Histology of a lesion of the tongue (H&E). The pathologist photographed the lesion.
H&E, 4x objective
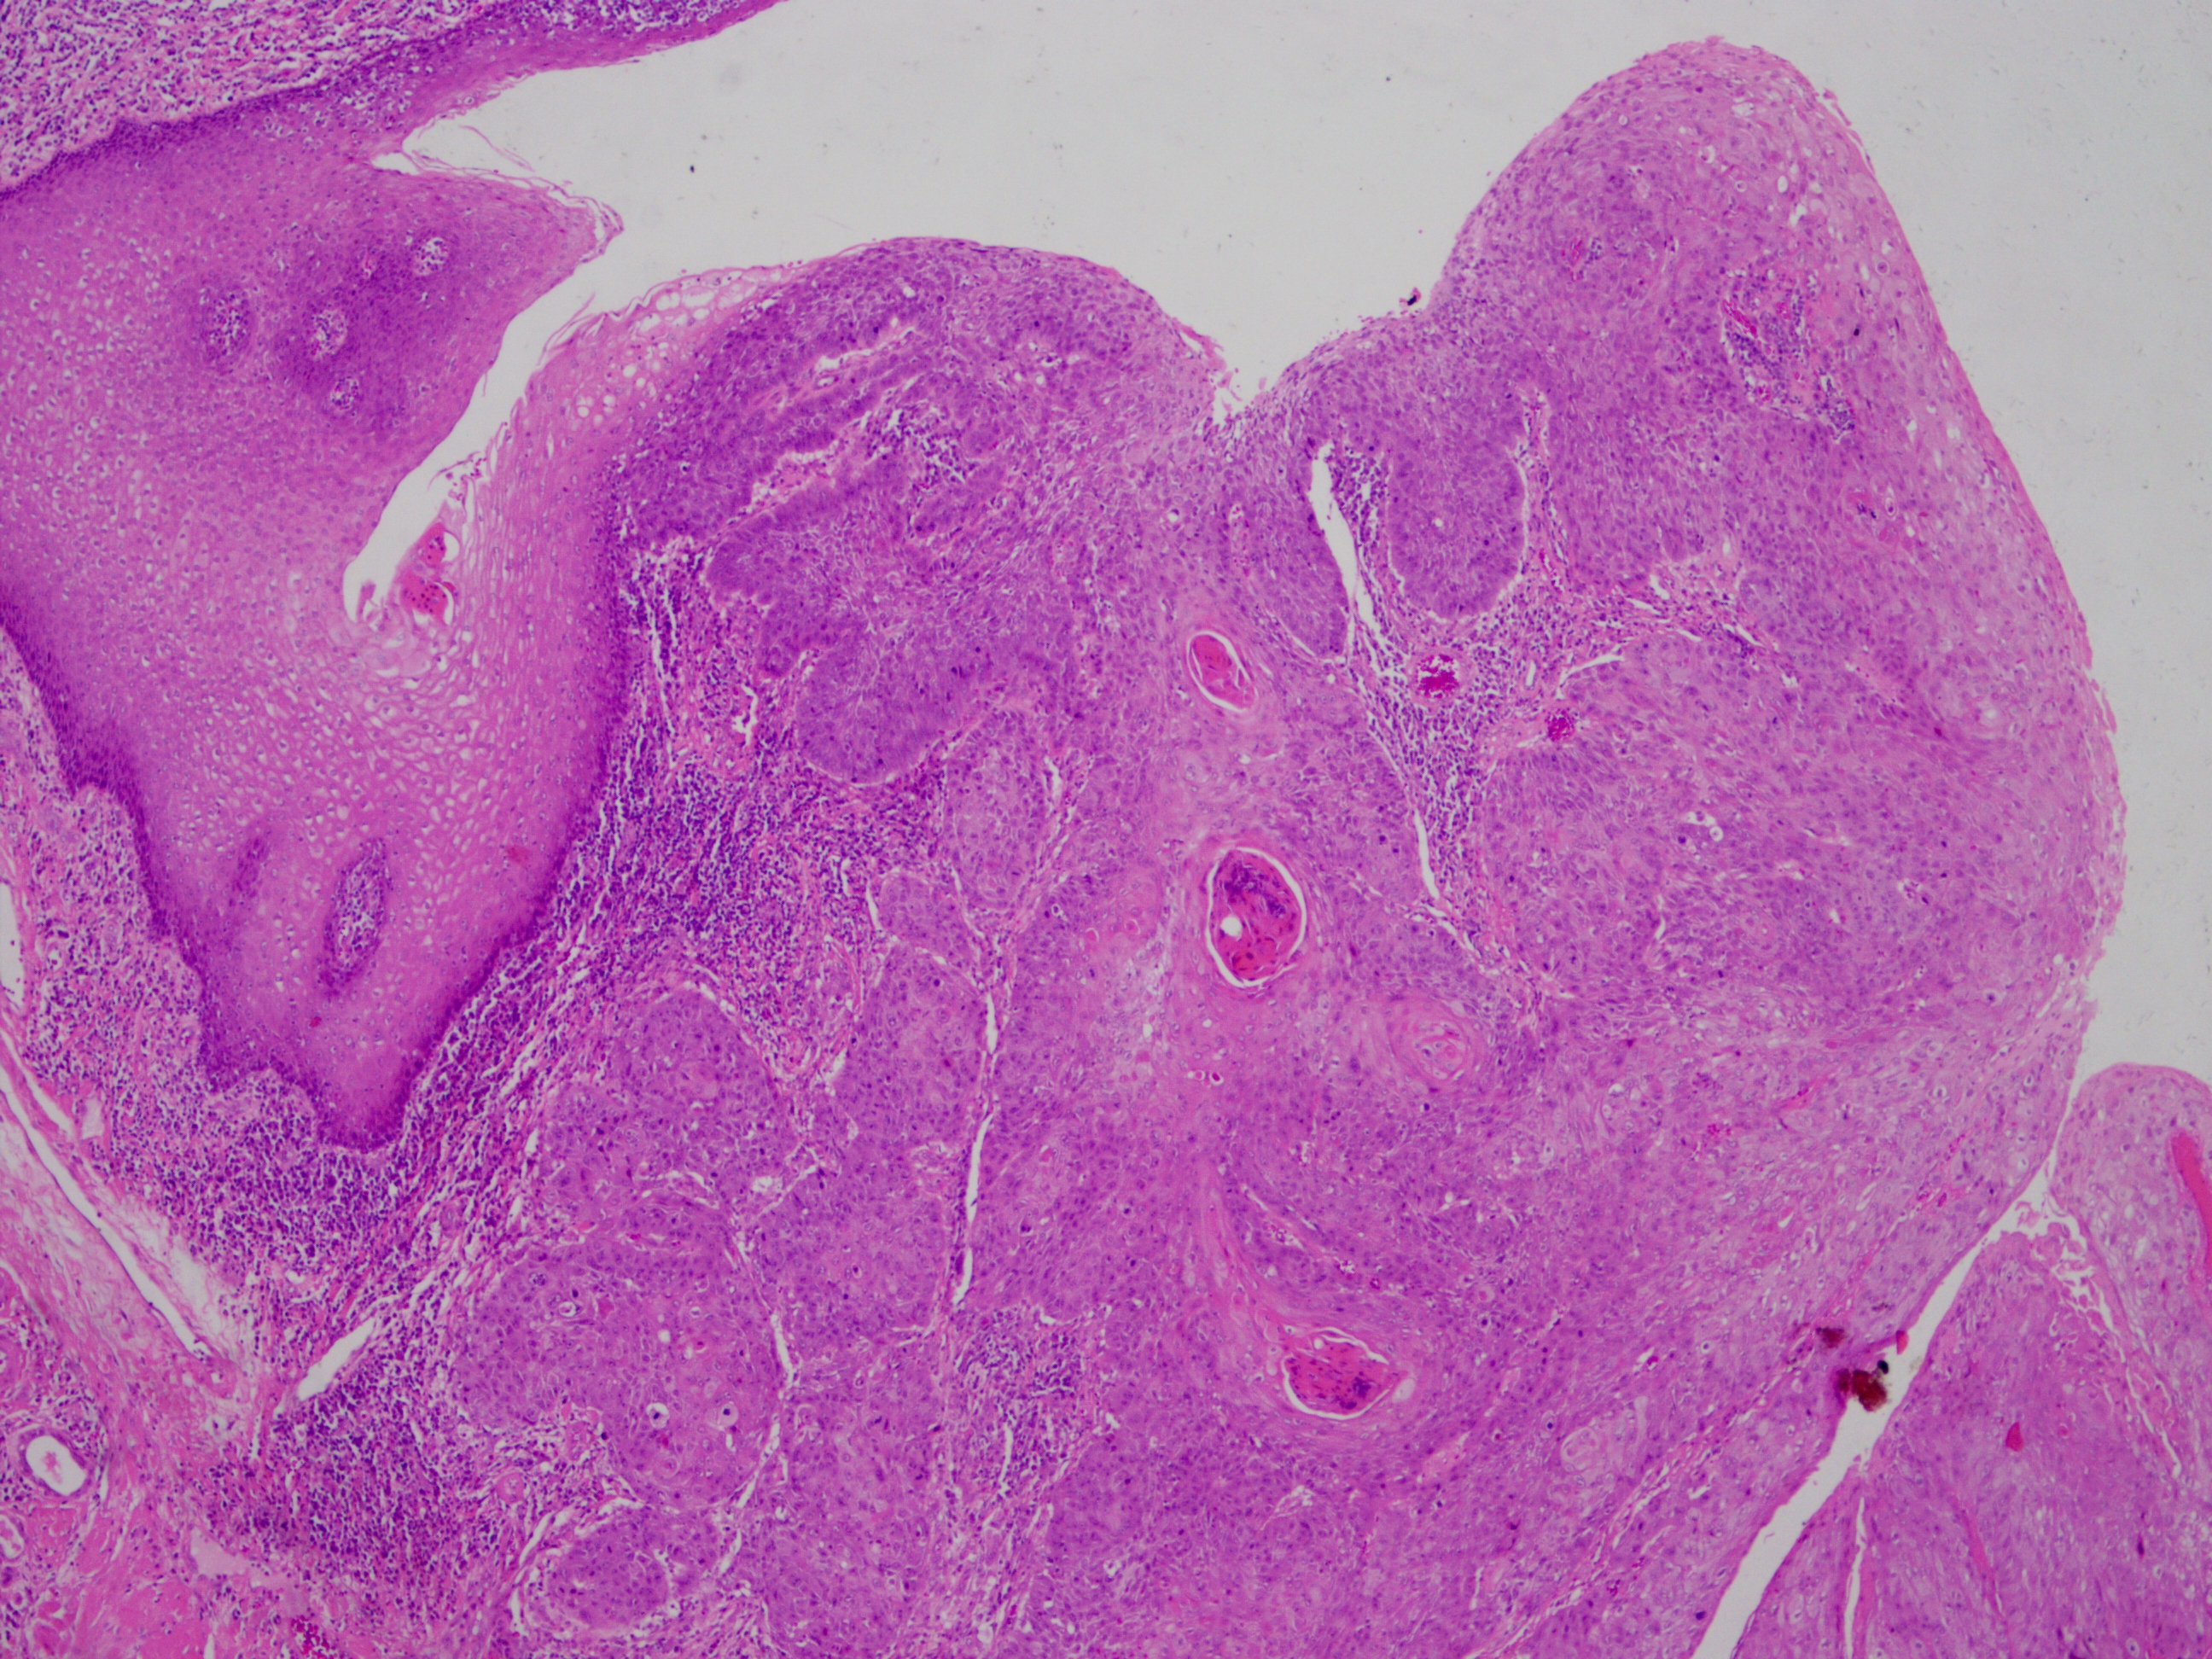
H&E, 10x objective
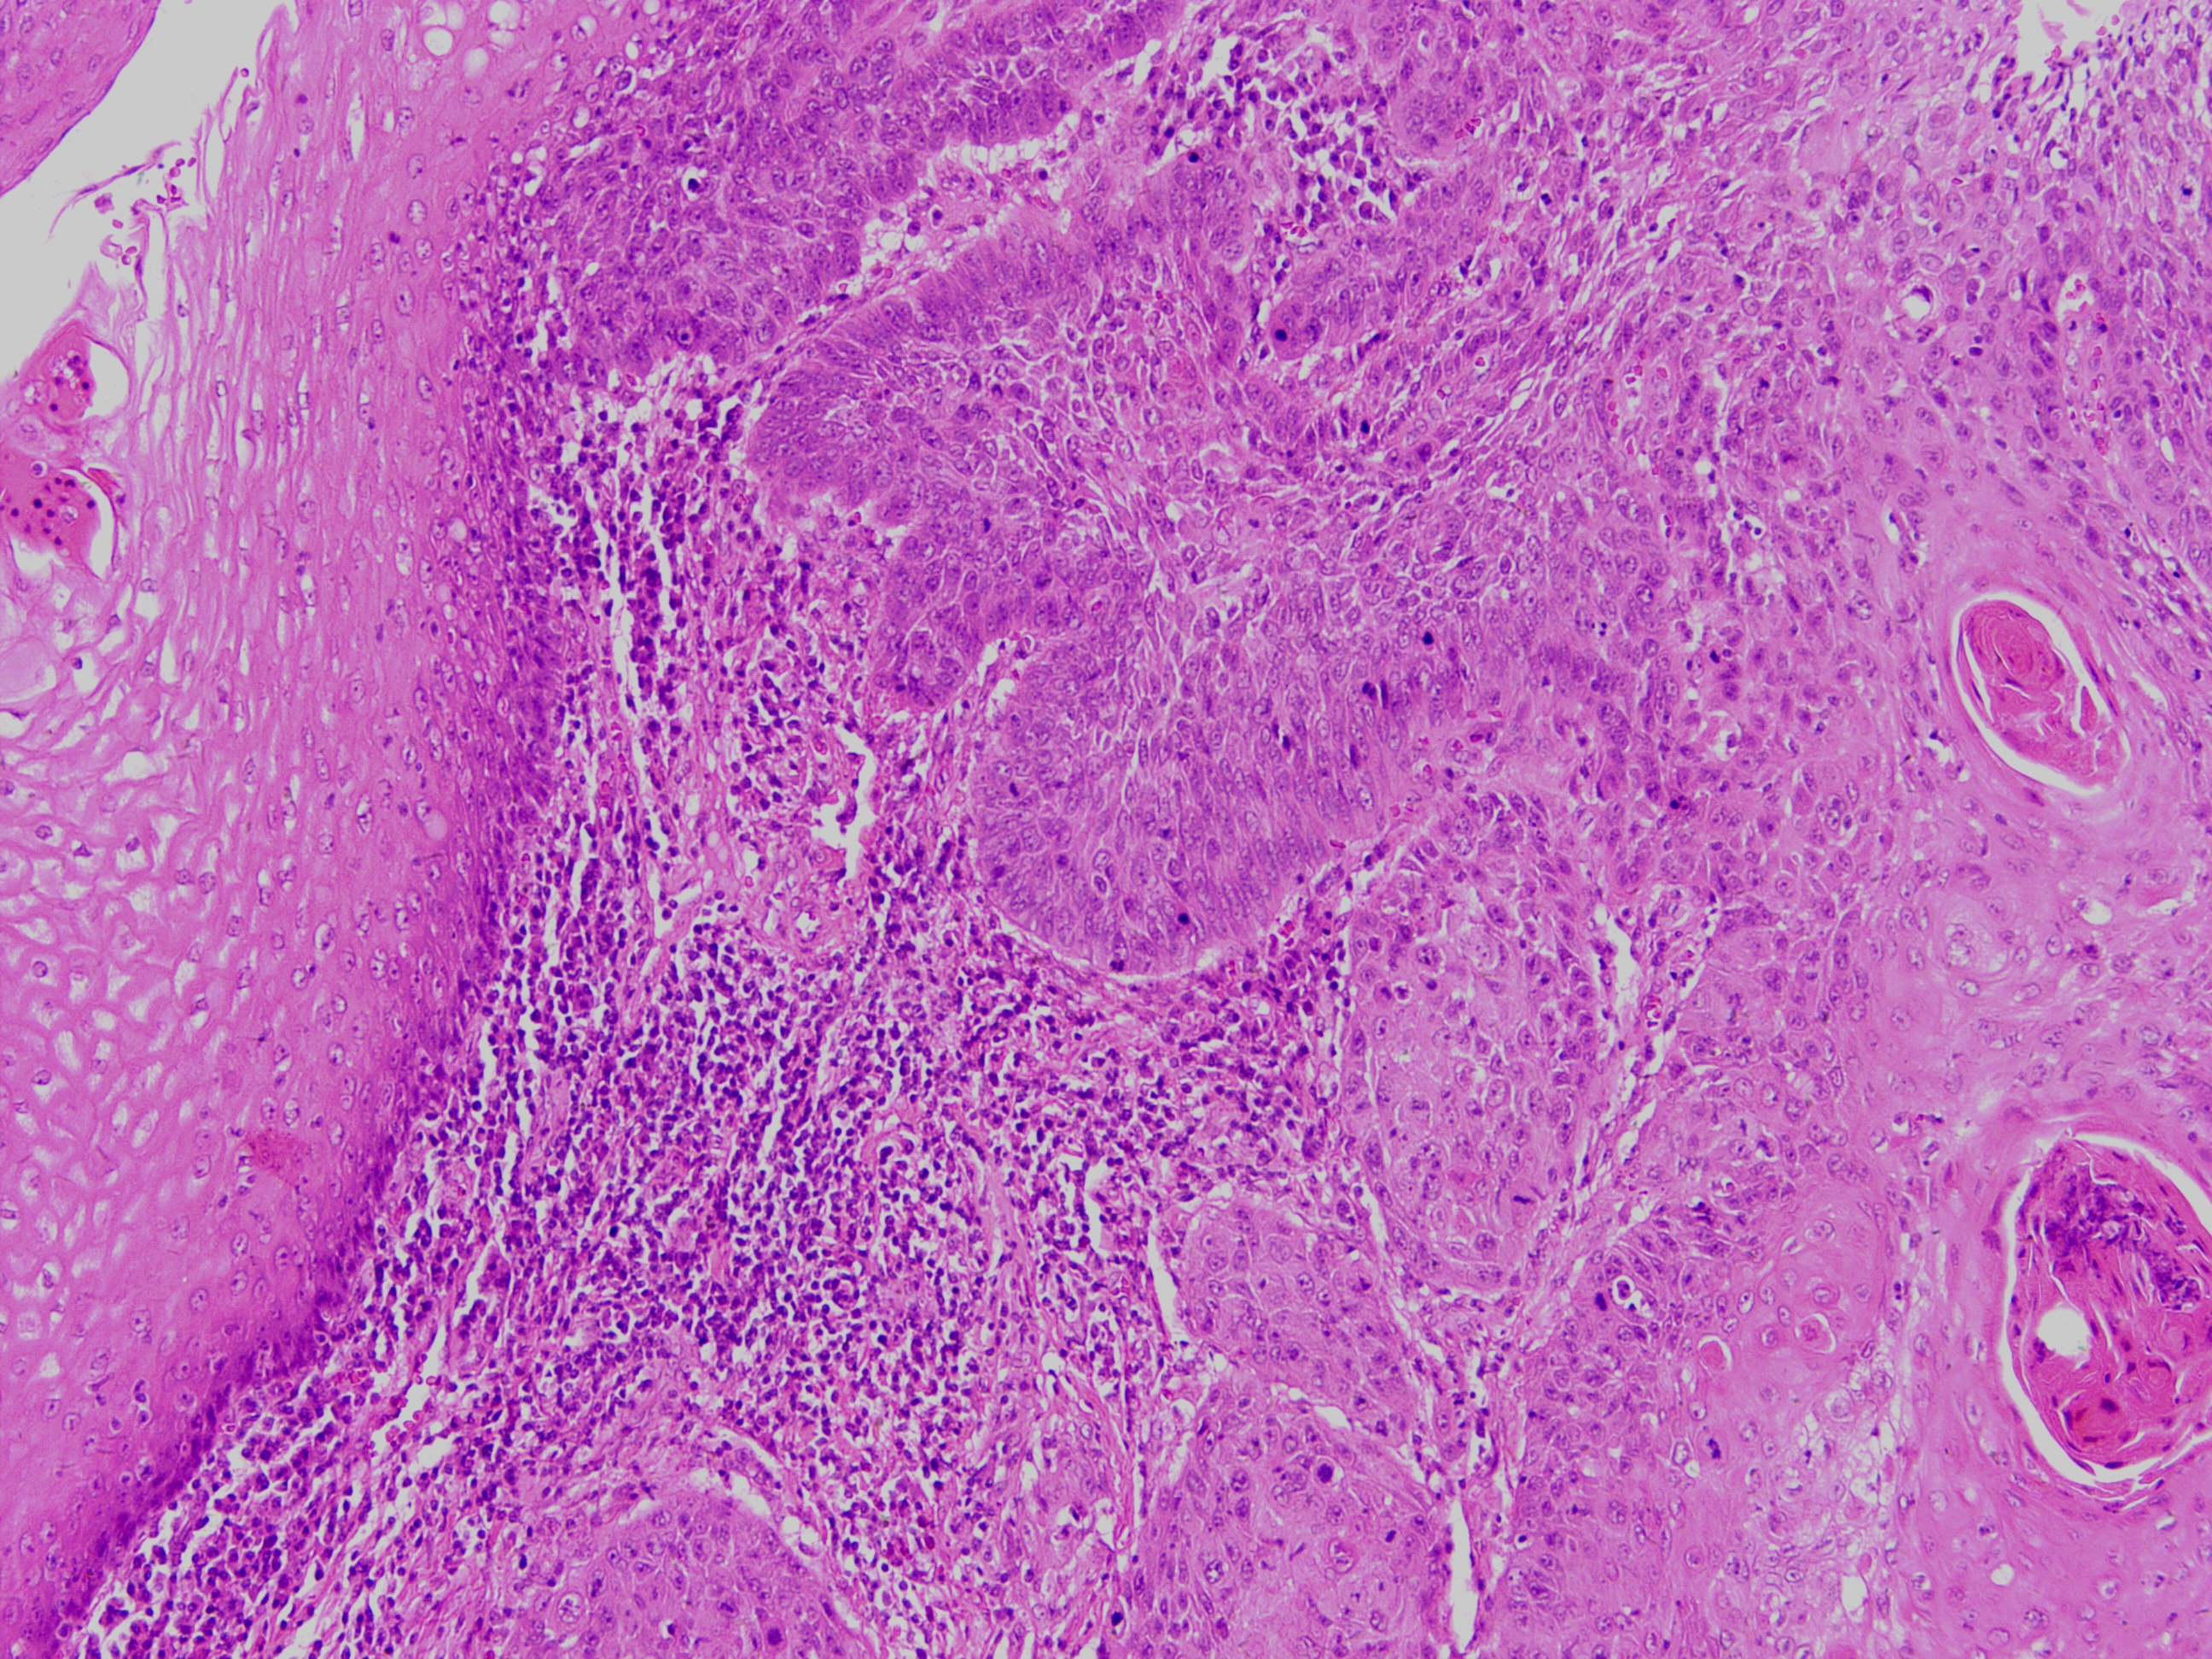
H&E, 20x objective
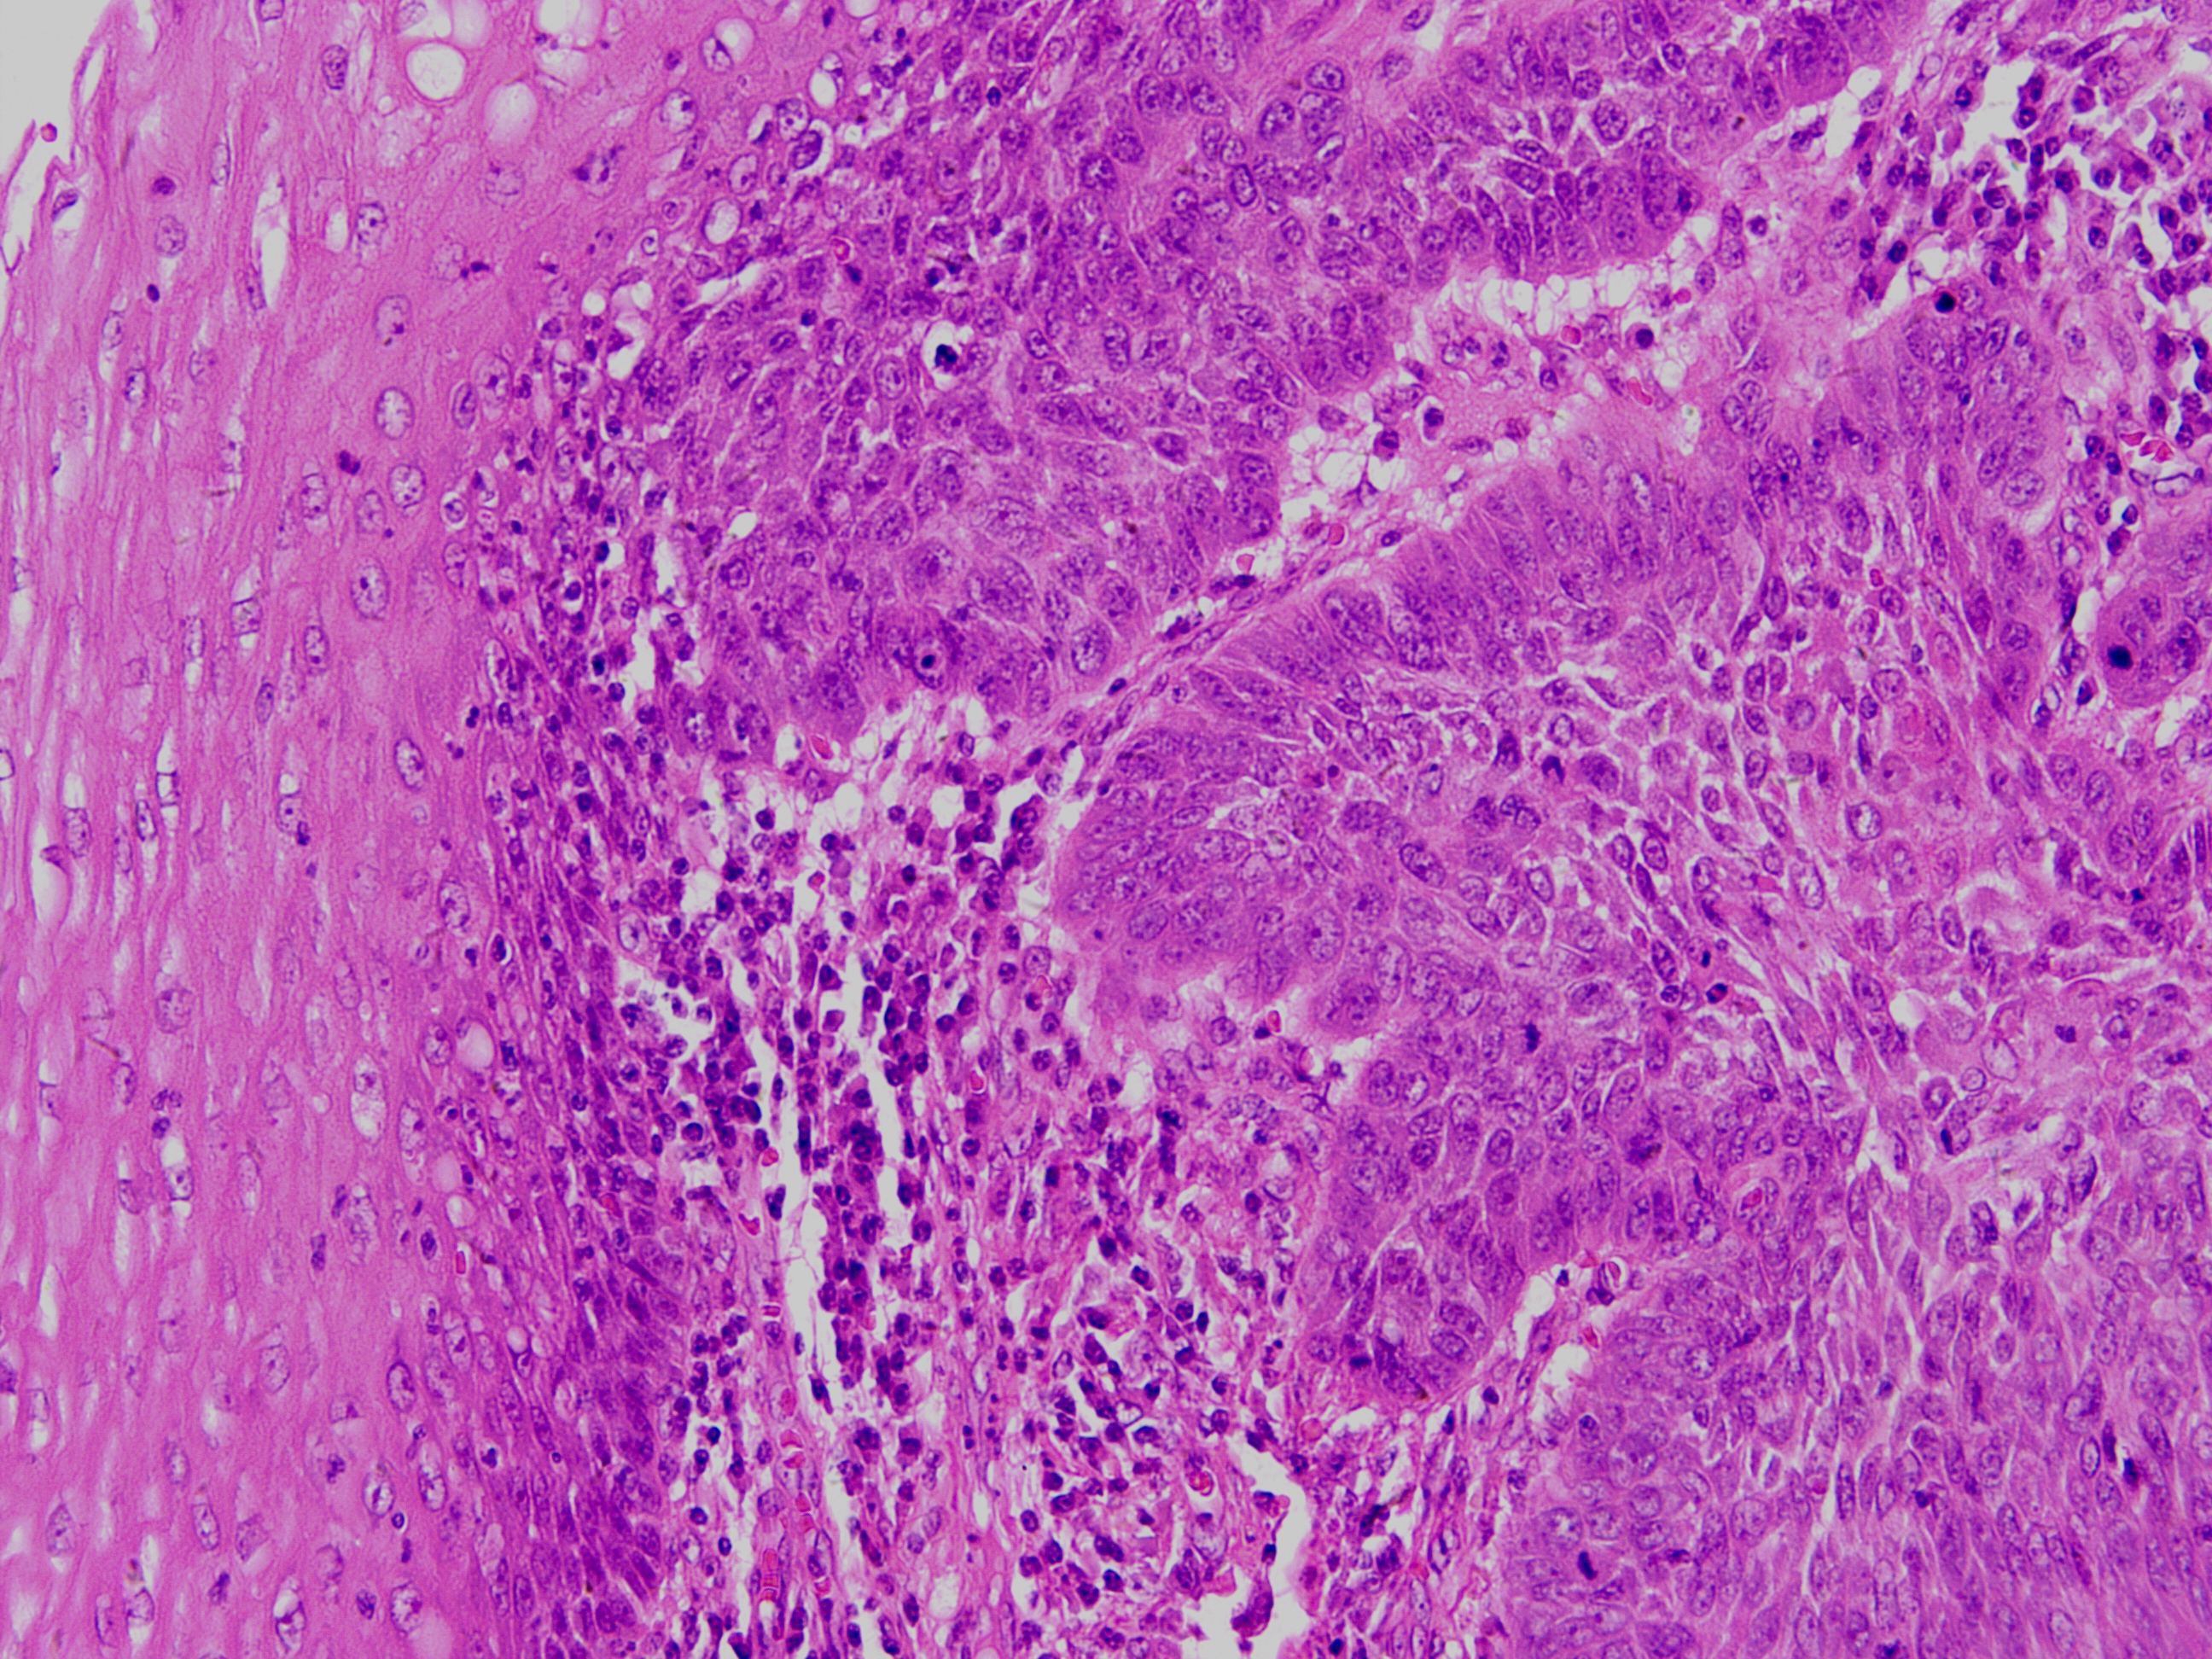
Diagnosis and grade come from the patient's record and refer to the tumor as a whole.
The diagnosis is oral squamous cell carcinoma, moderately differentiated.